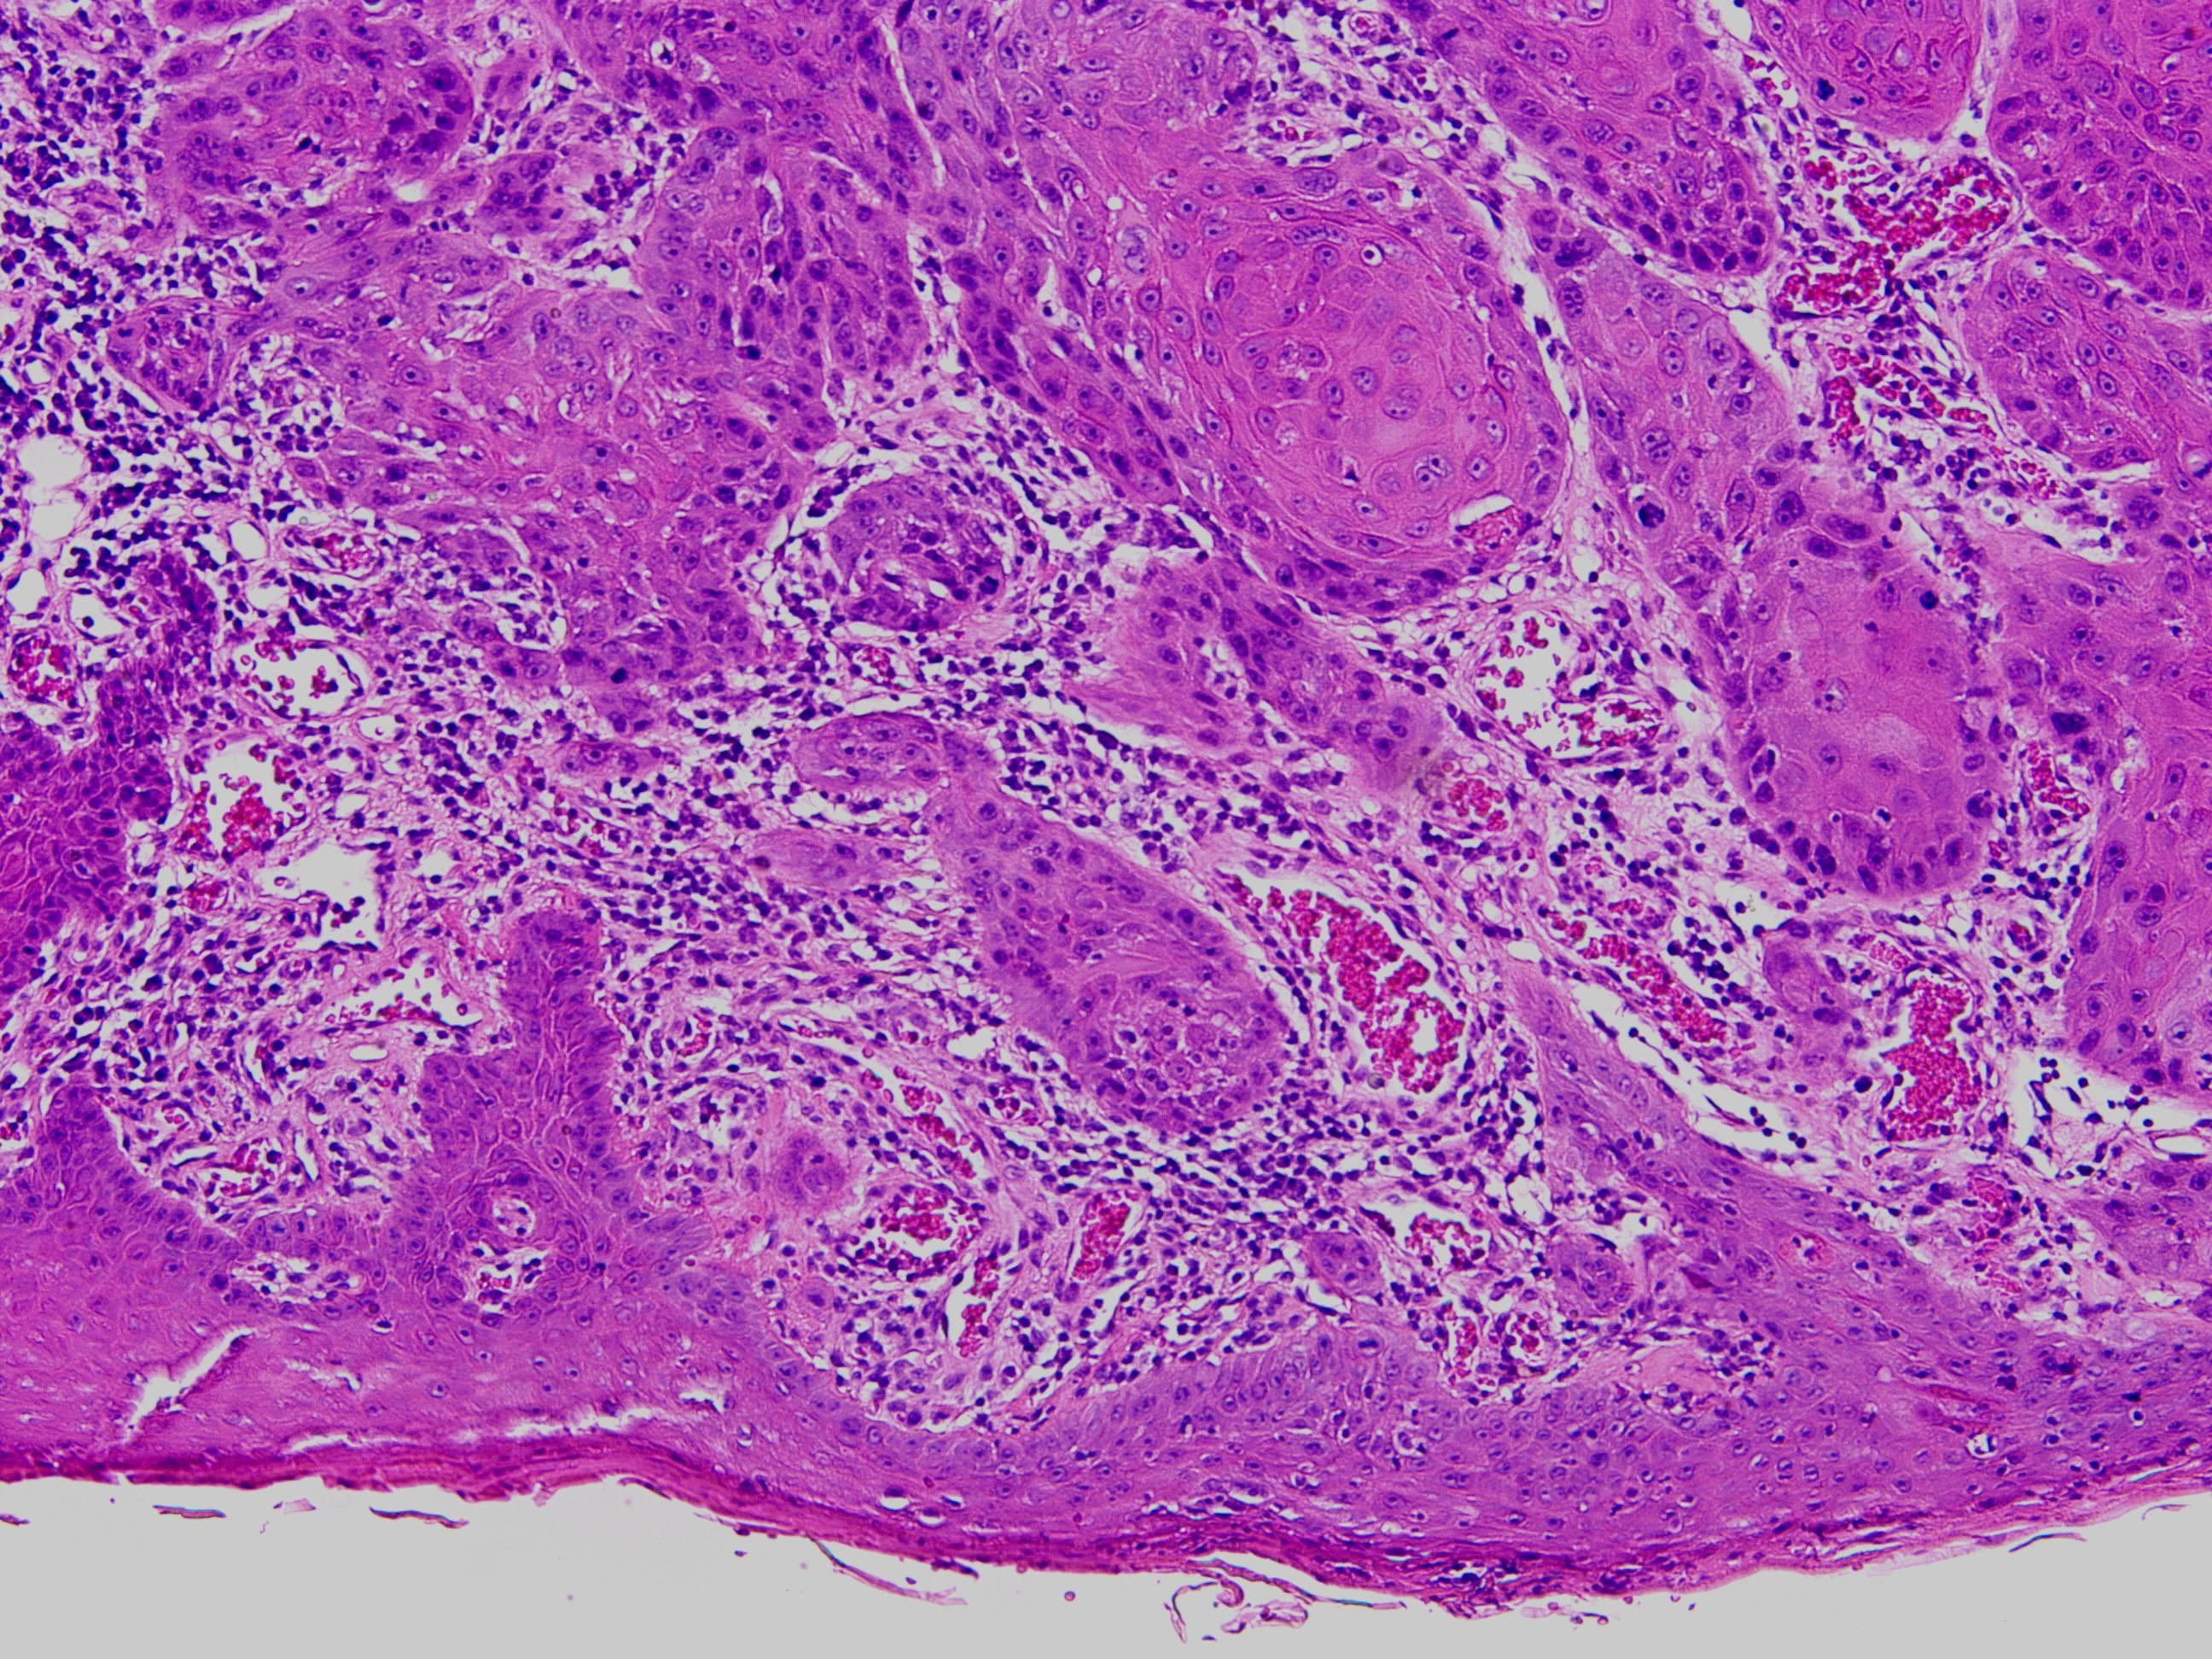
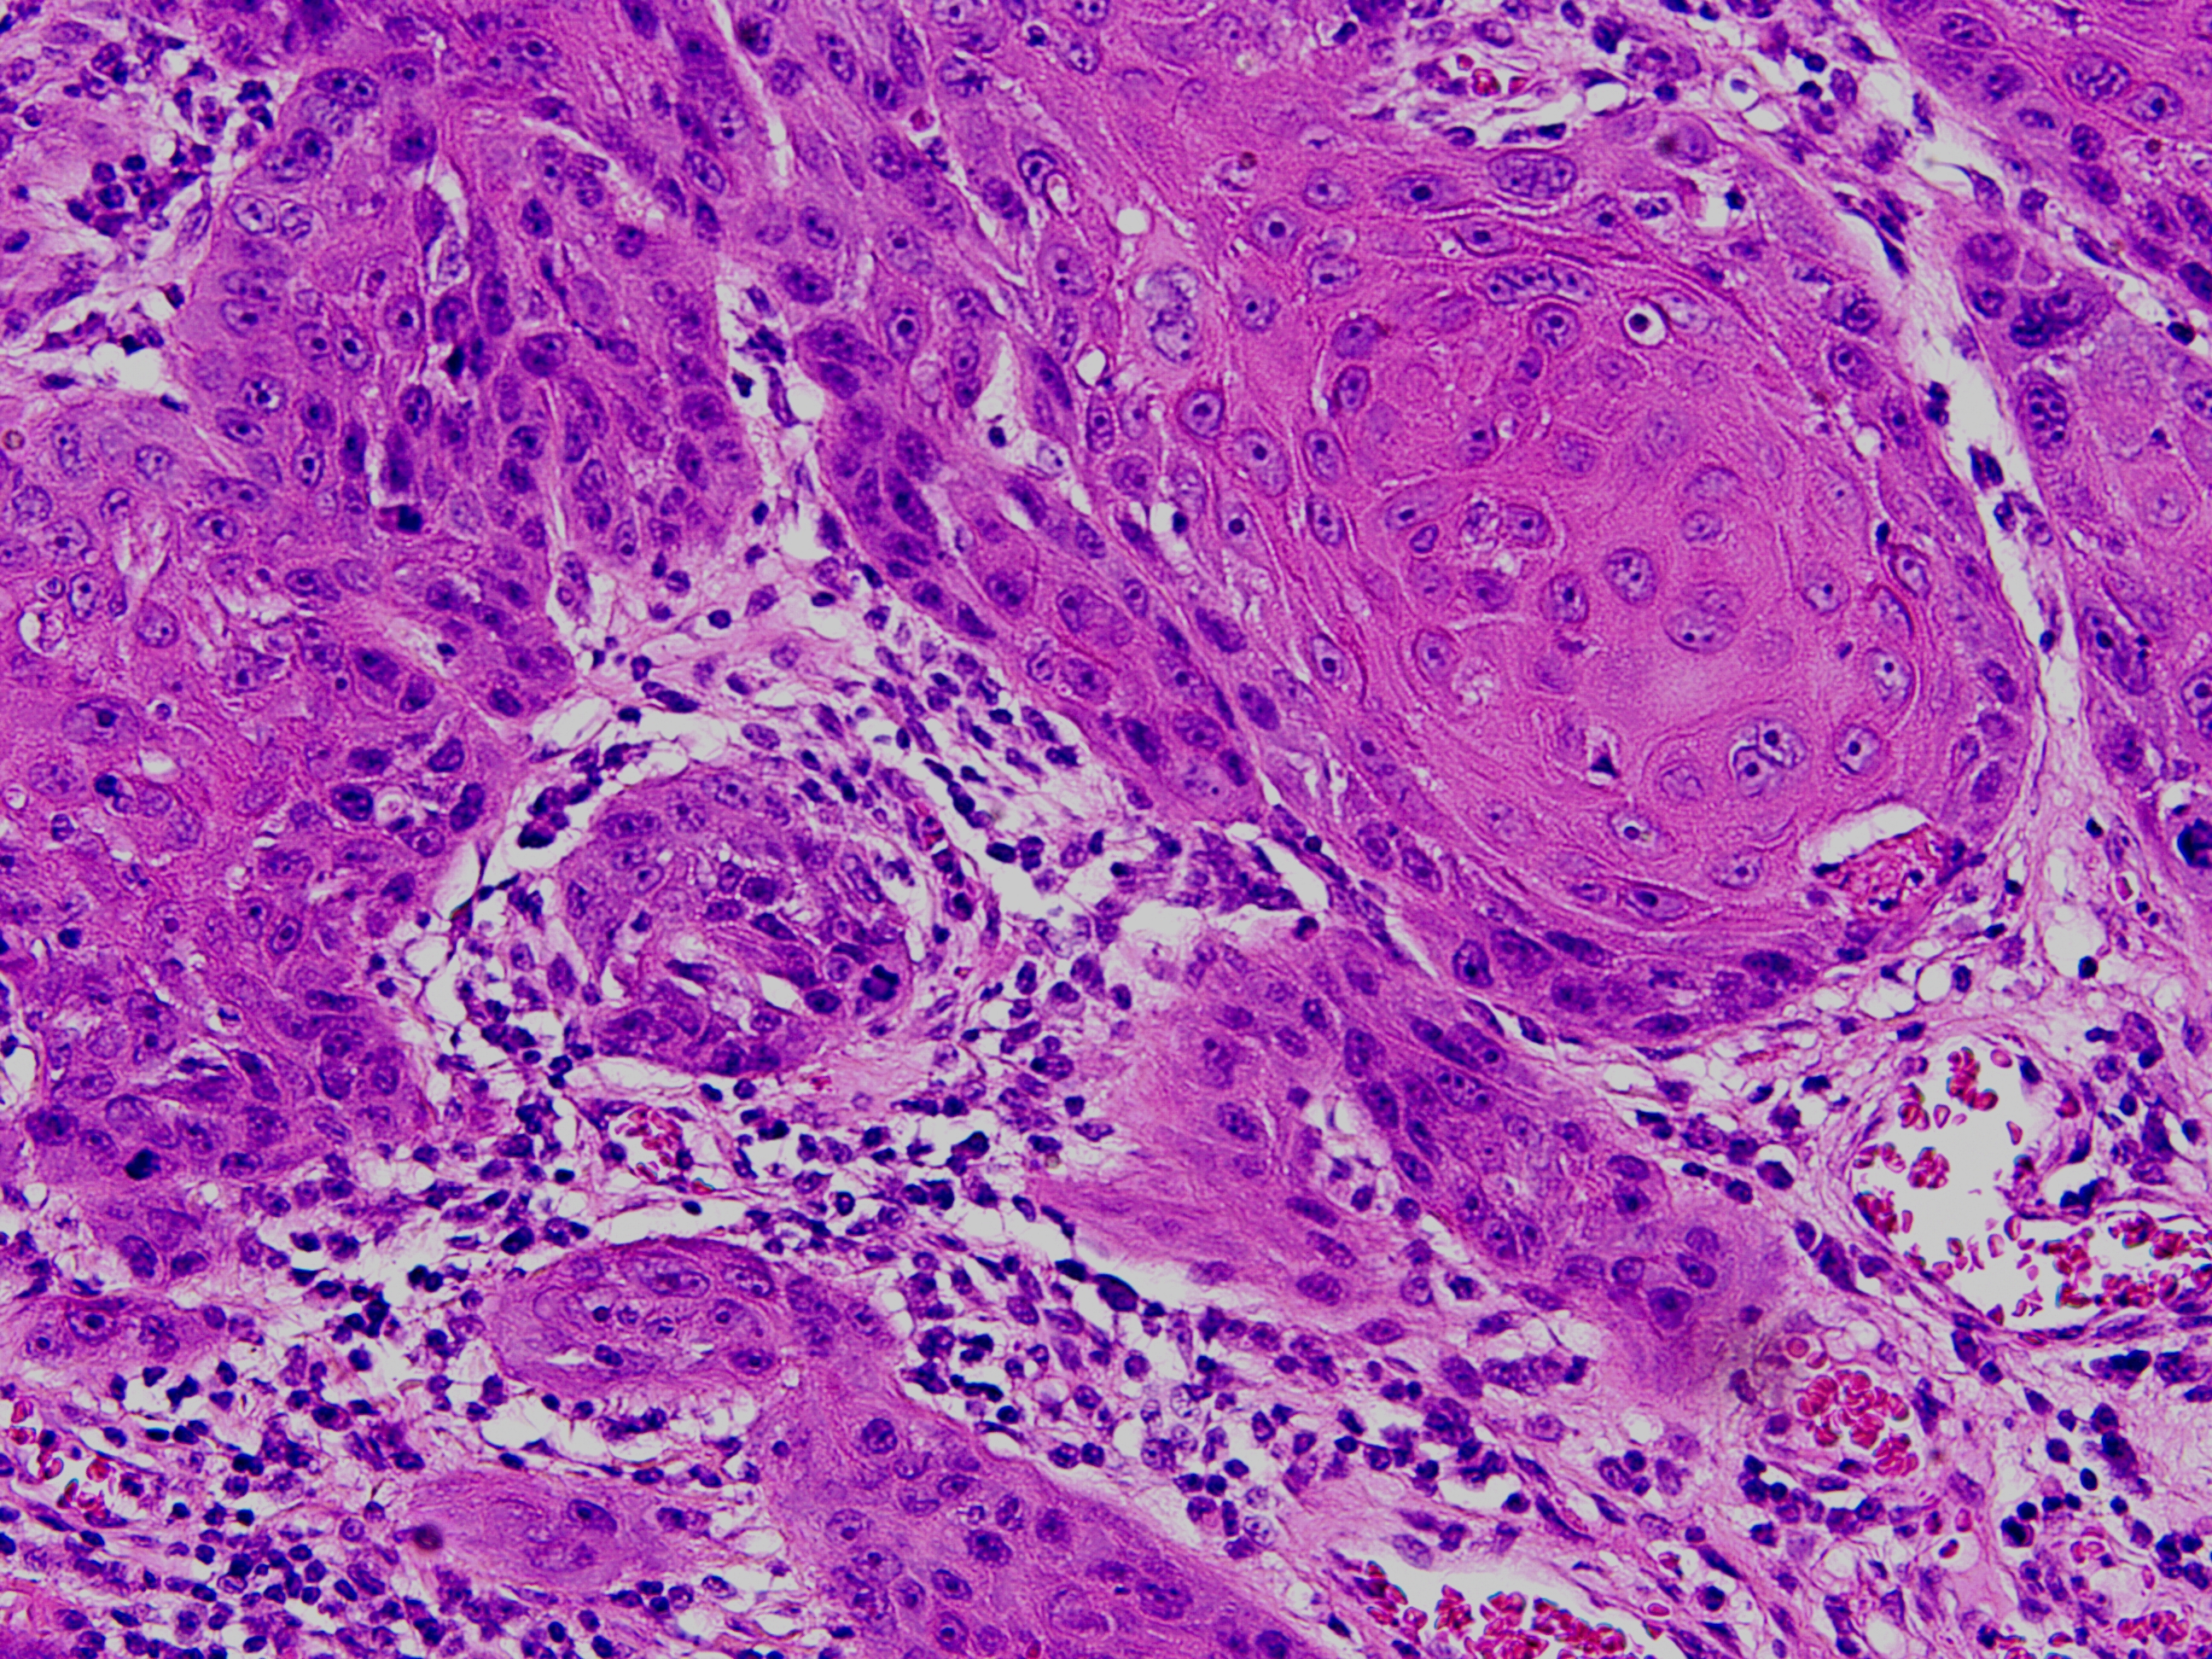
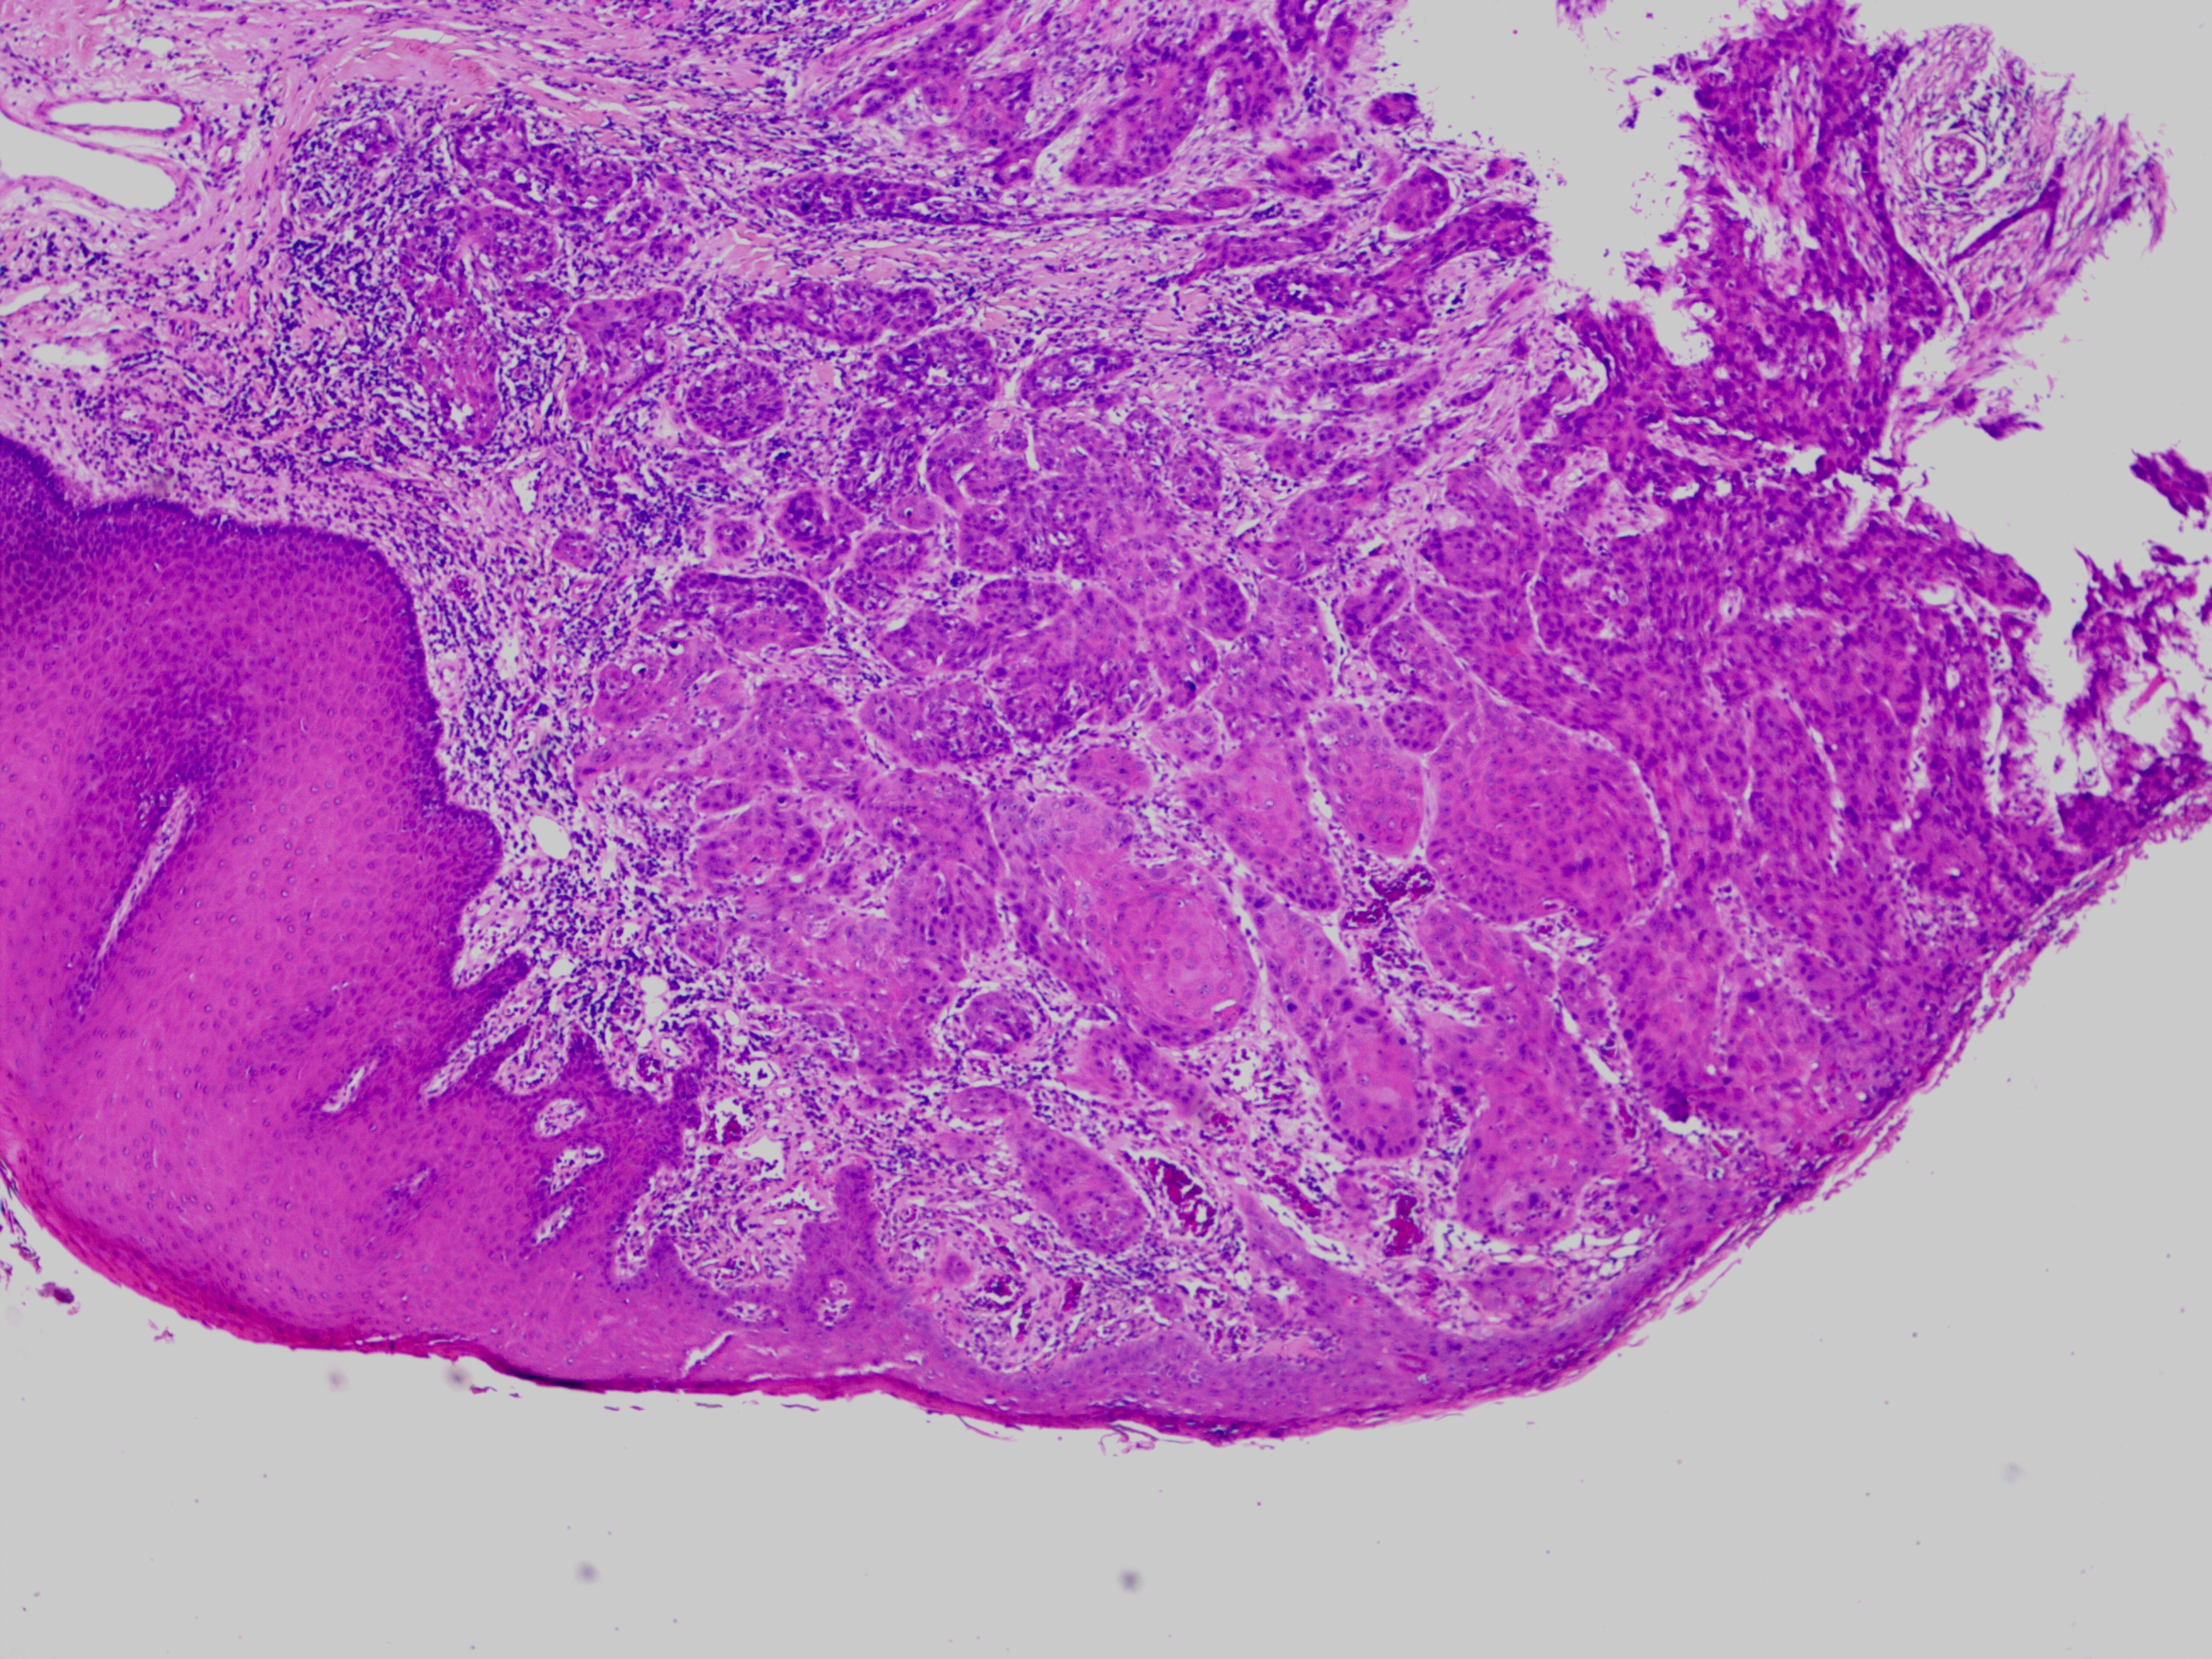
Three views of one area at total magnifications of 100×, 200× and 40×, in that order: a lesion removed from the tongue, stained with H&E, showing the tumor.
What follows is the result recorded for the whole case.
Diagnosis: oral squamous cell carcinoma
Histologic grade: moderately differentiated